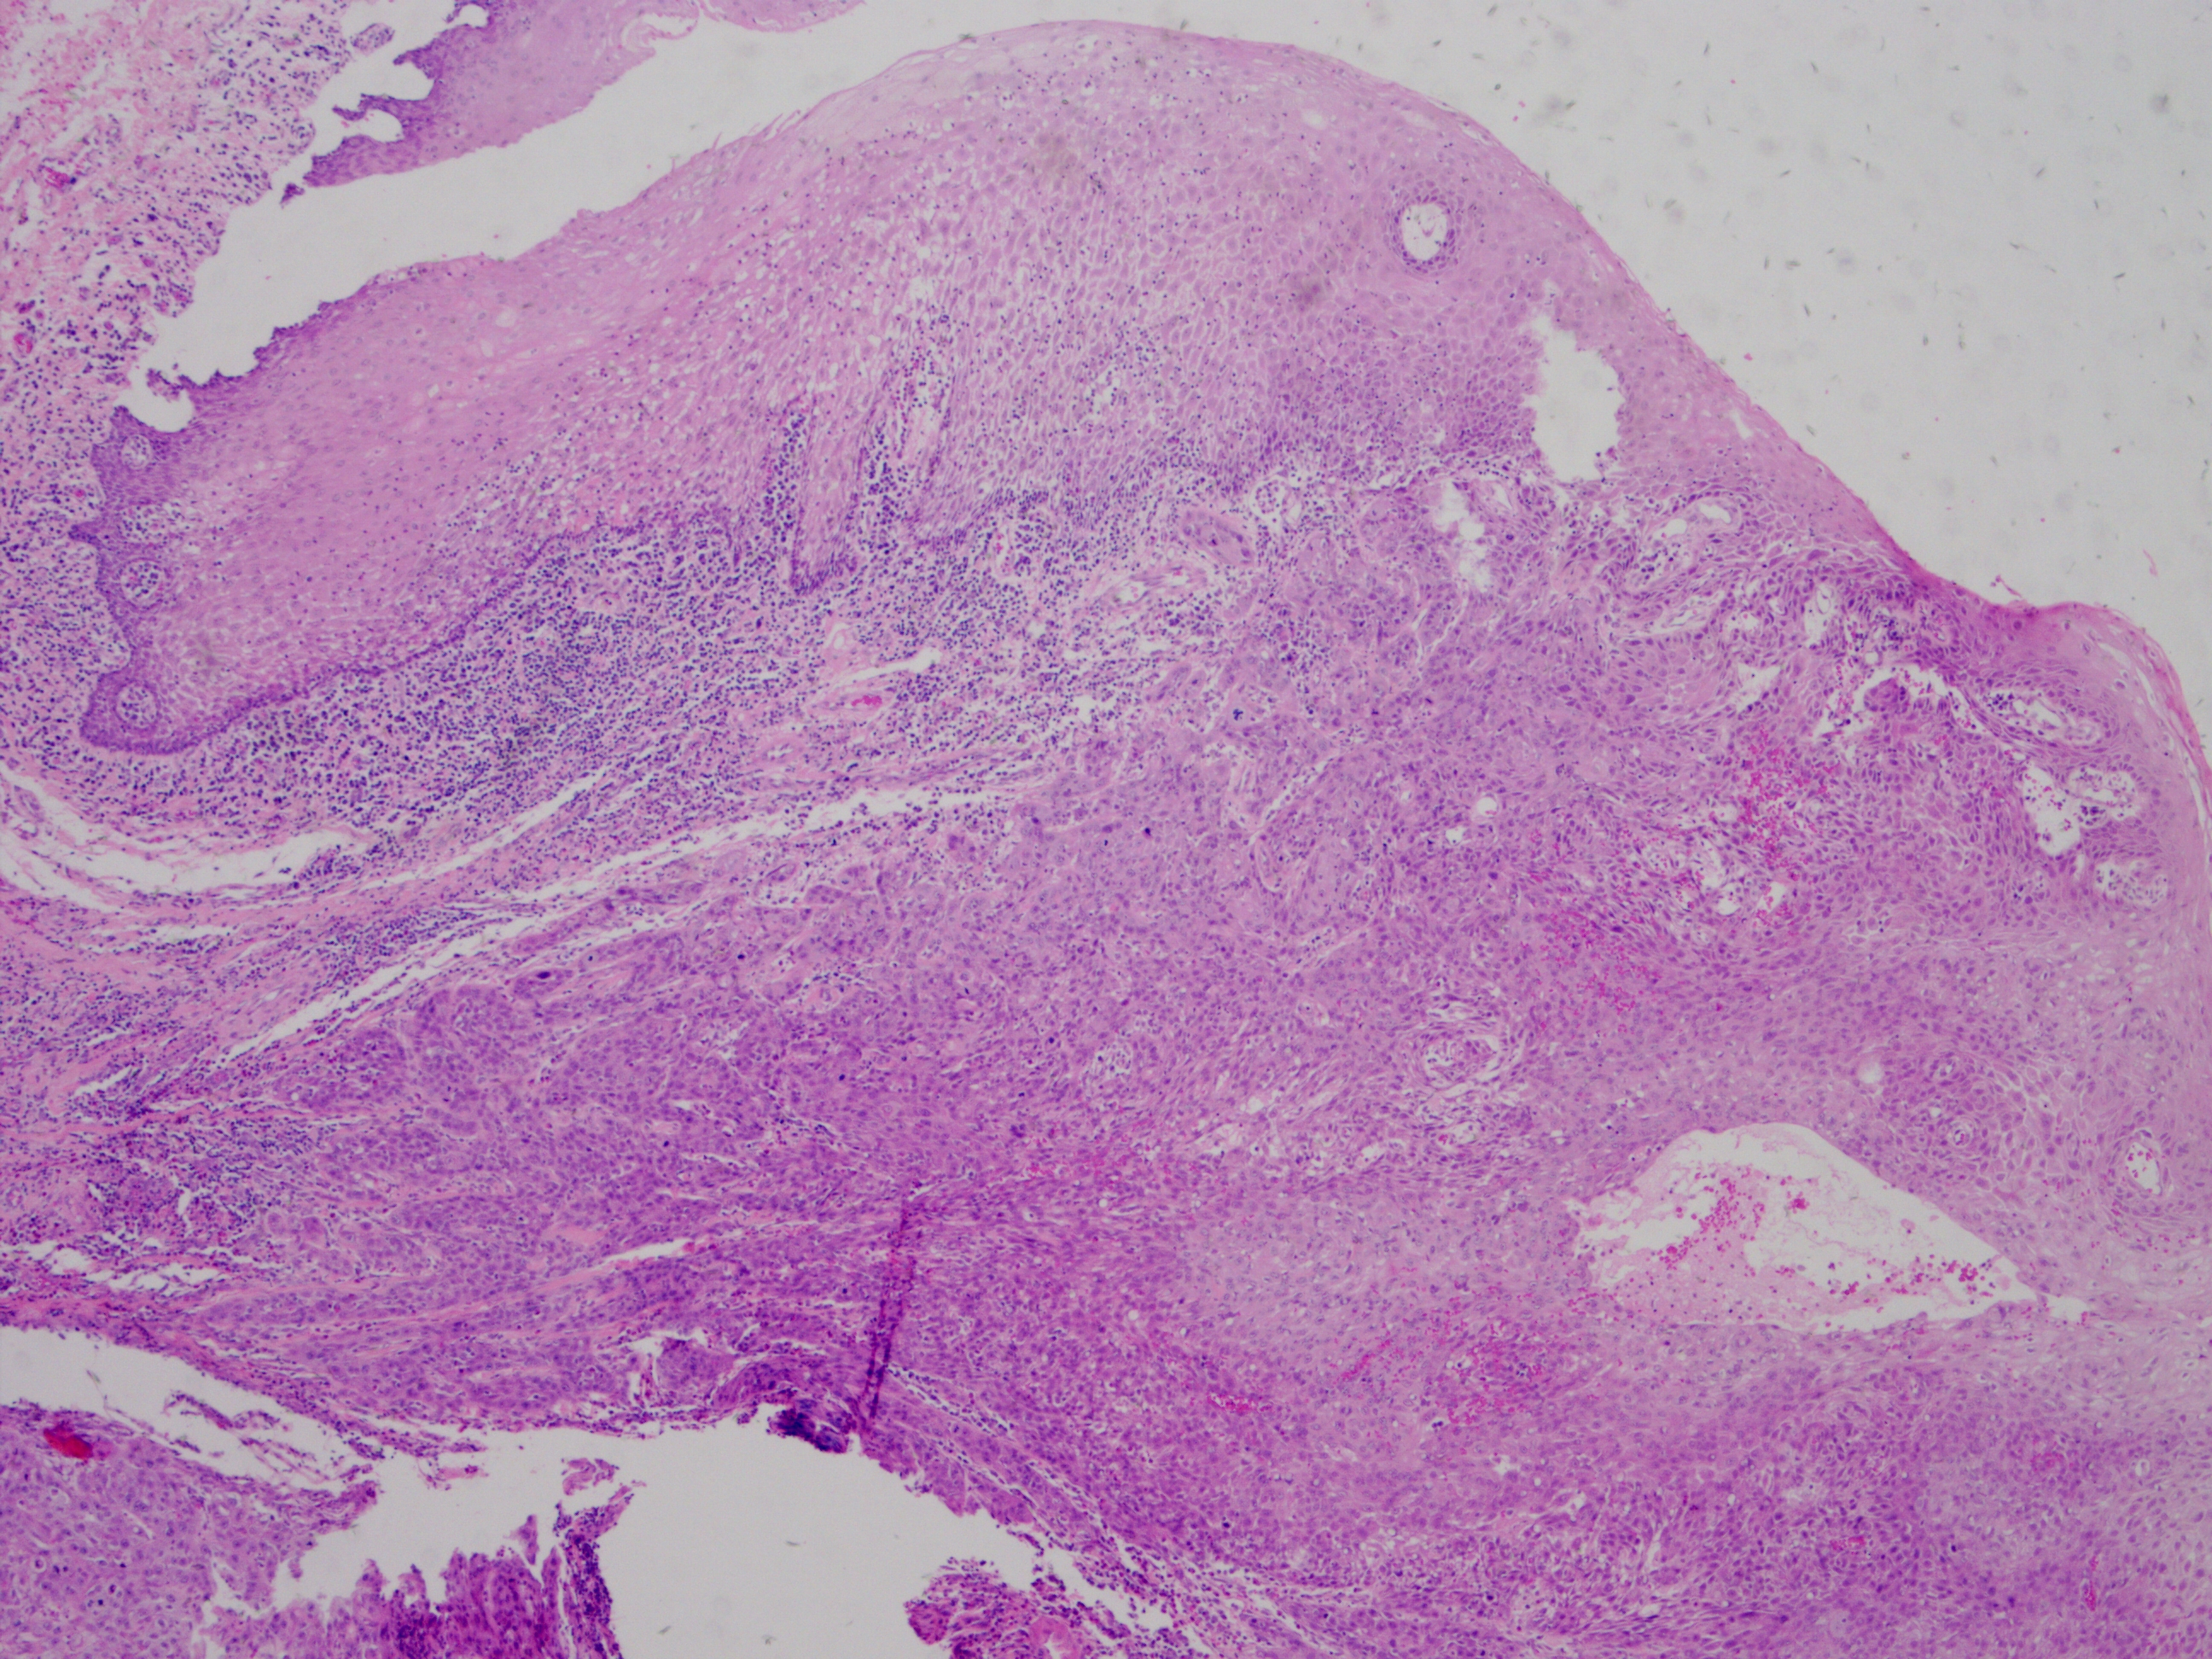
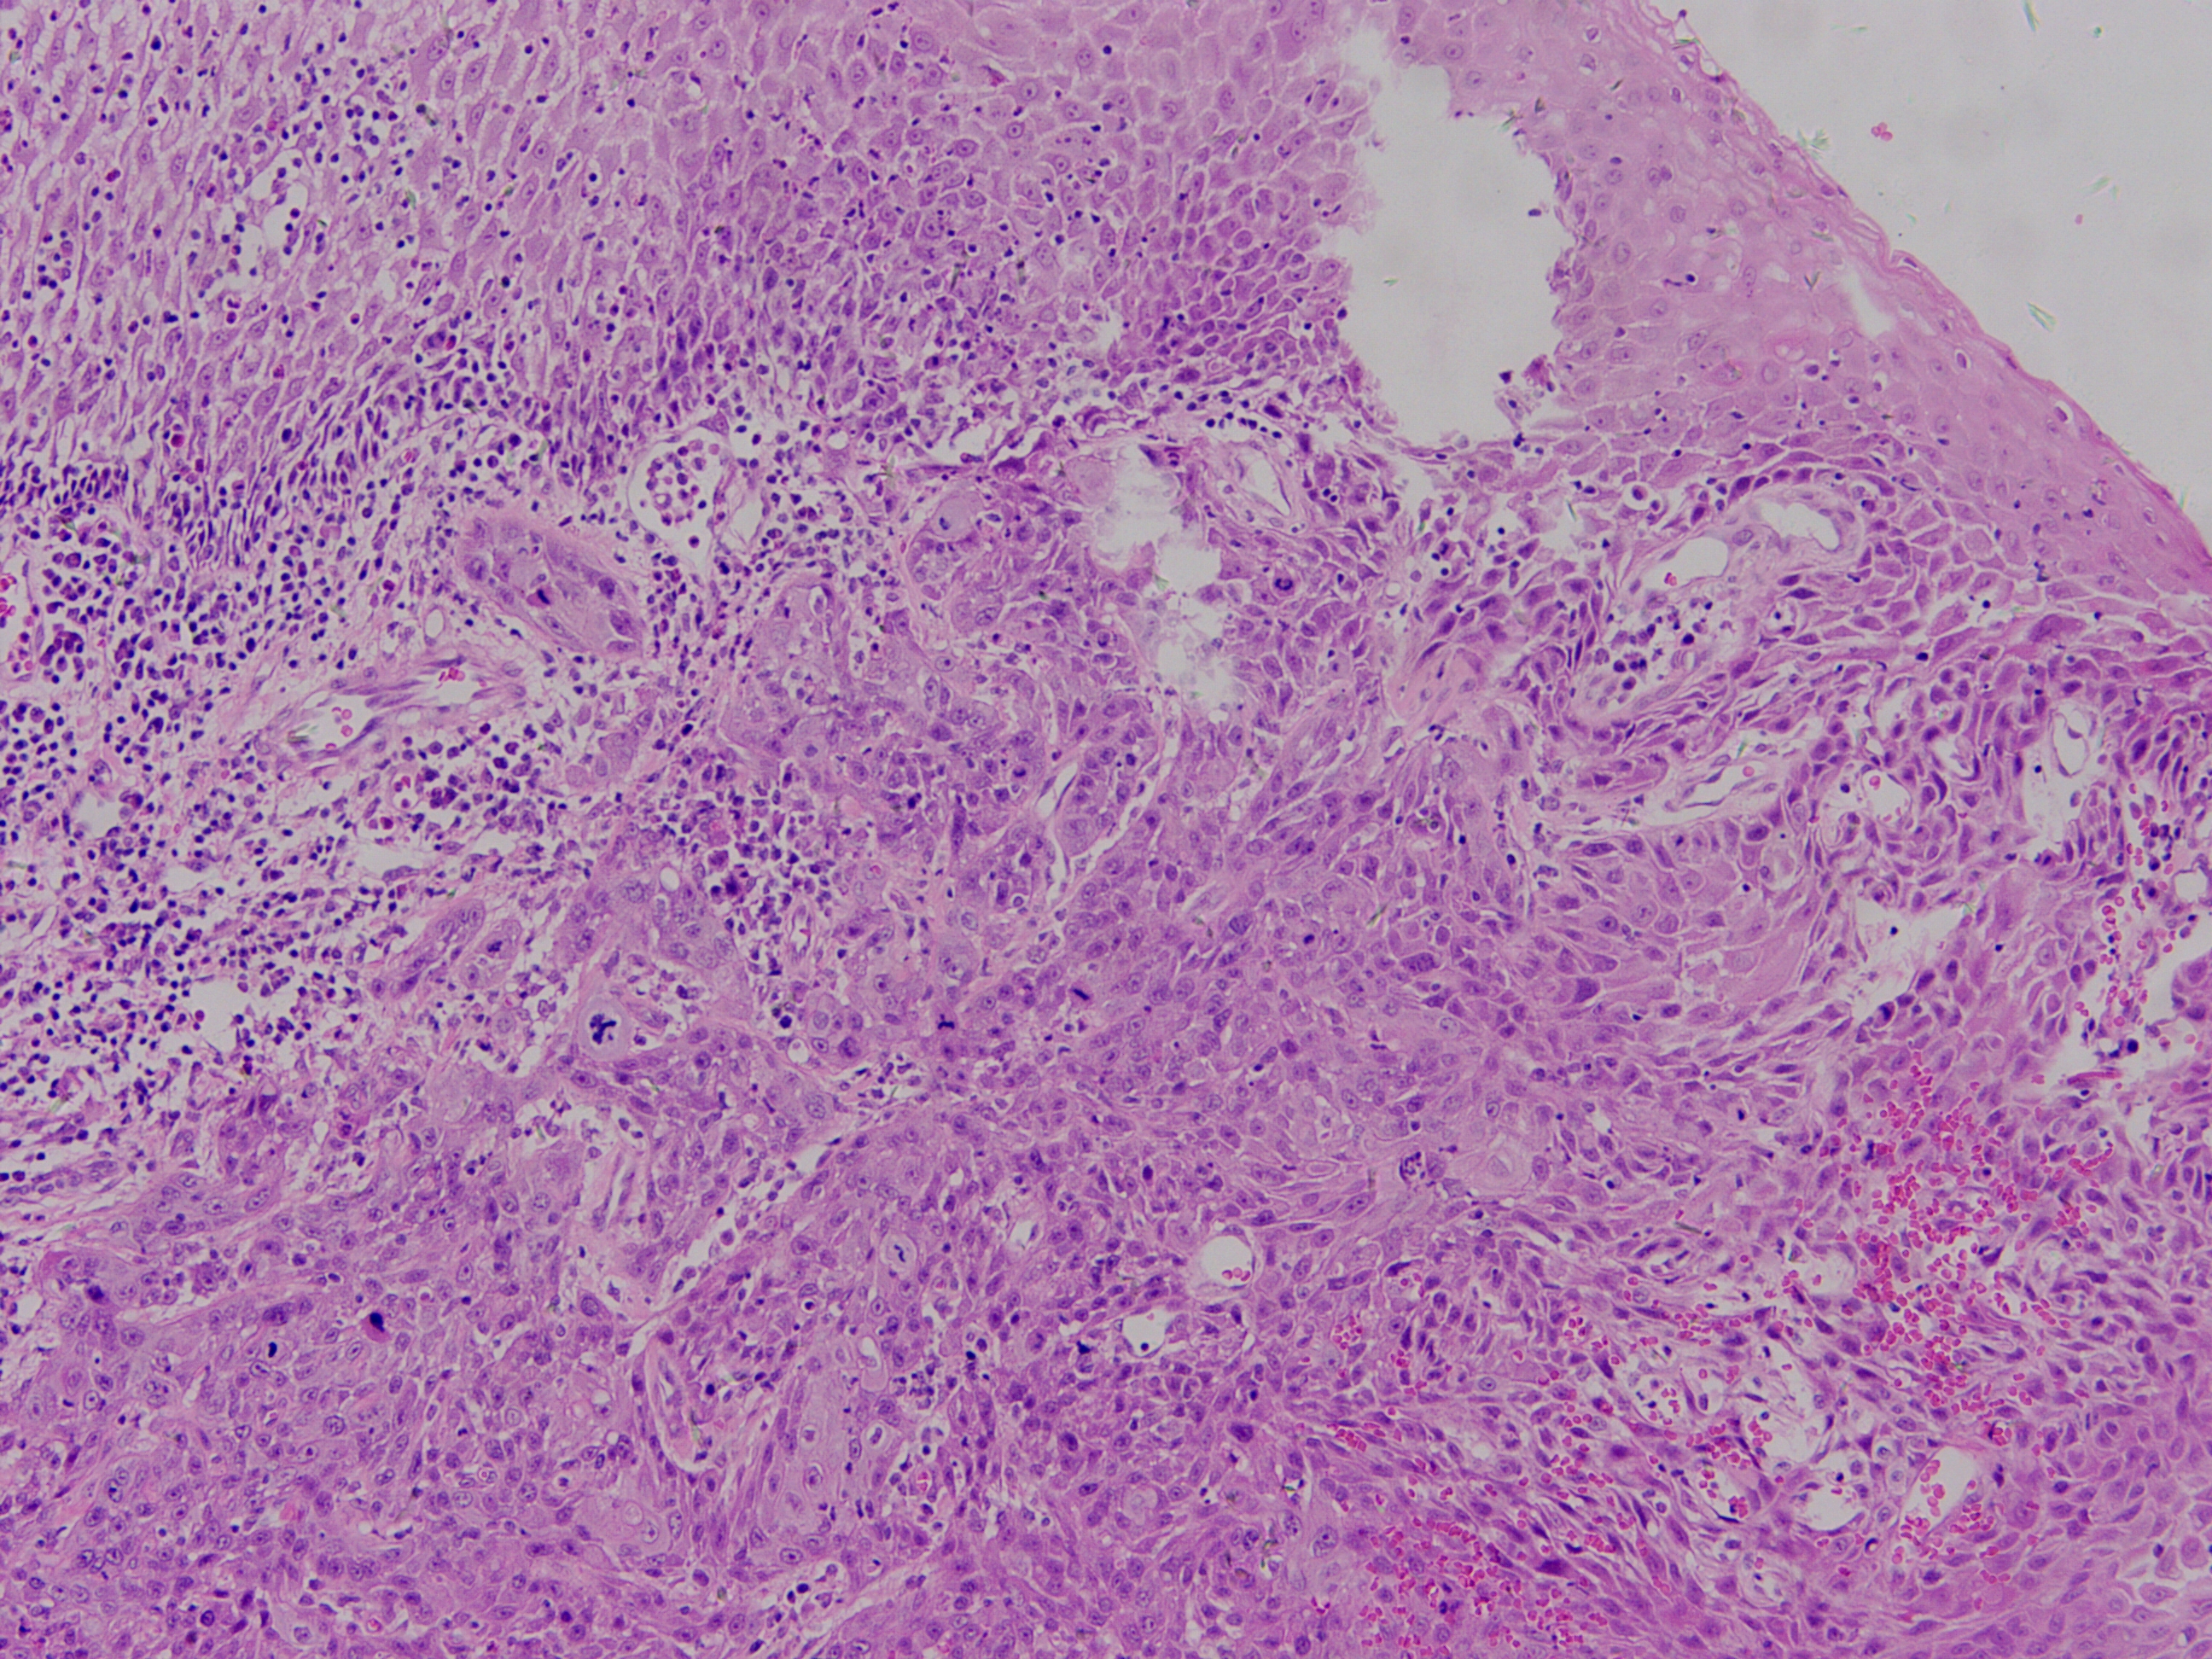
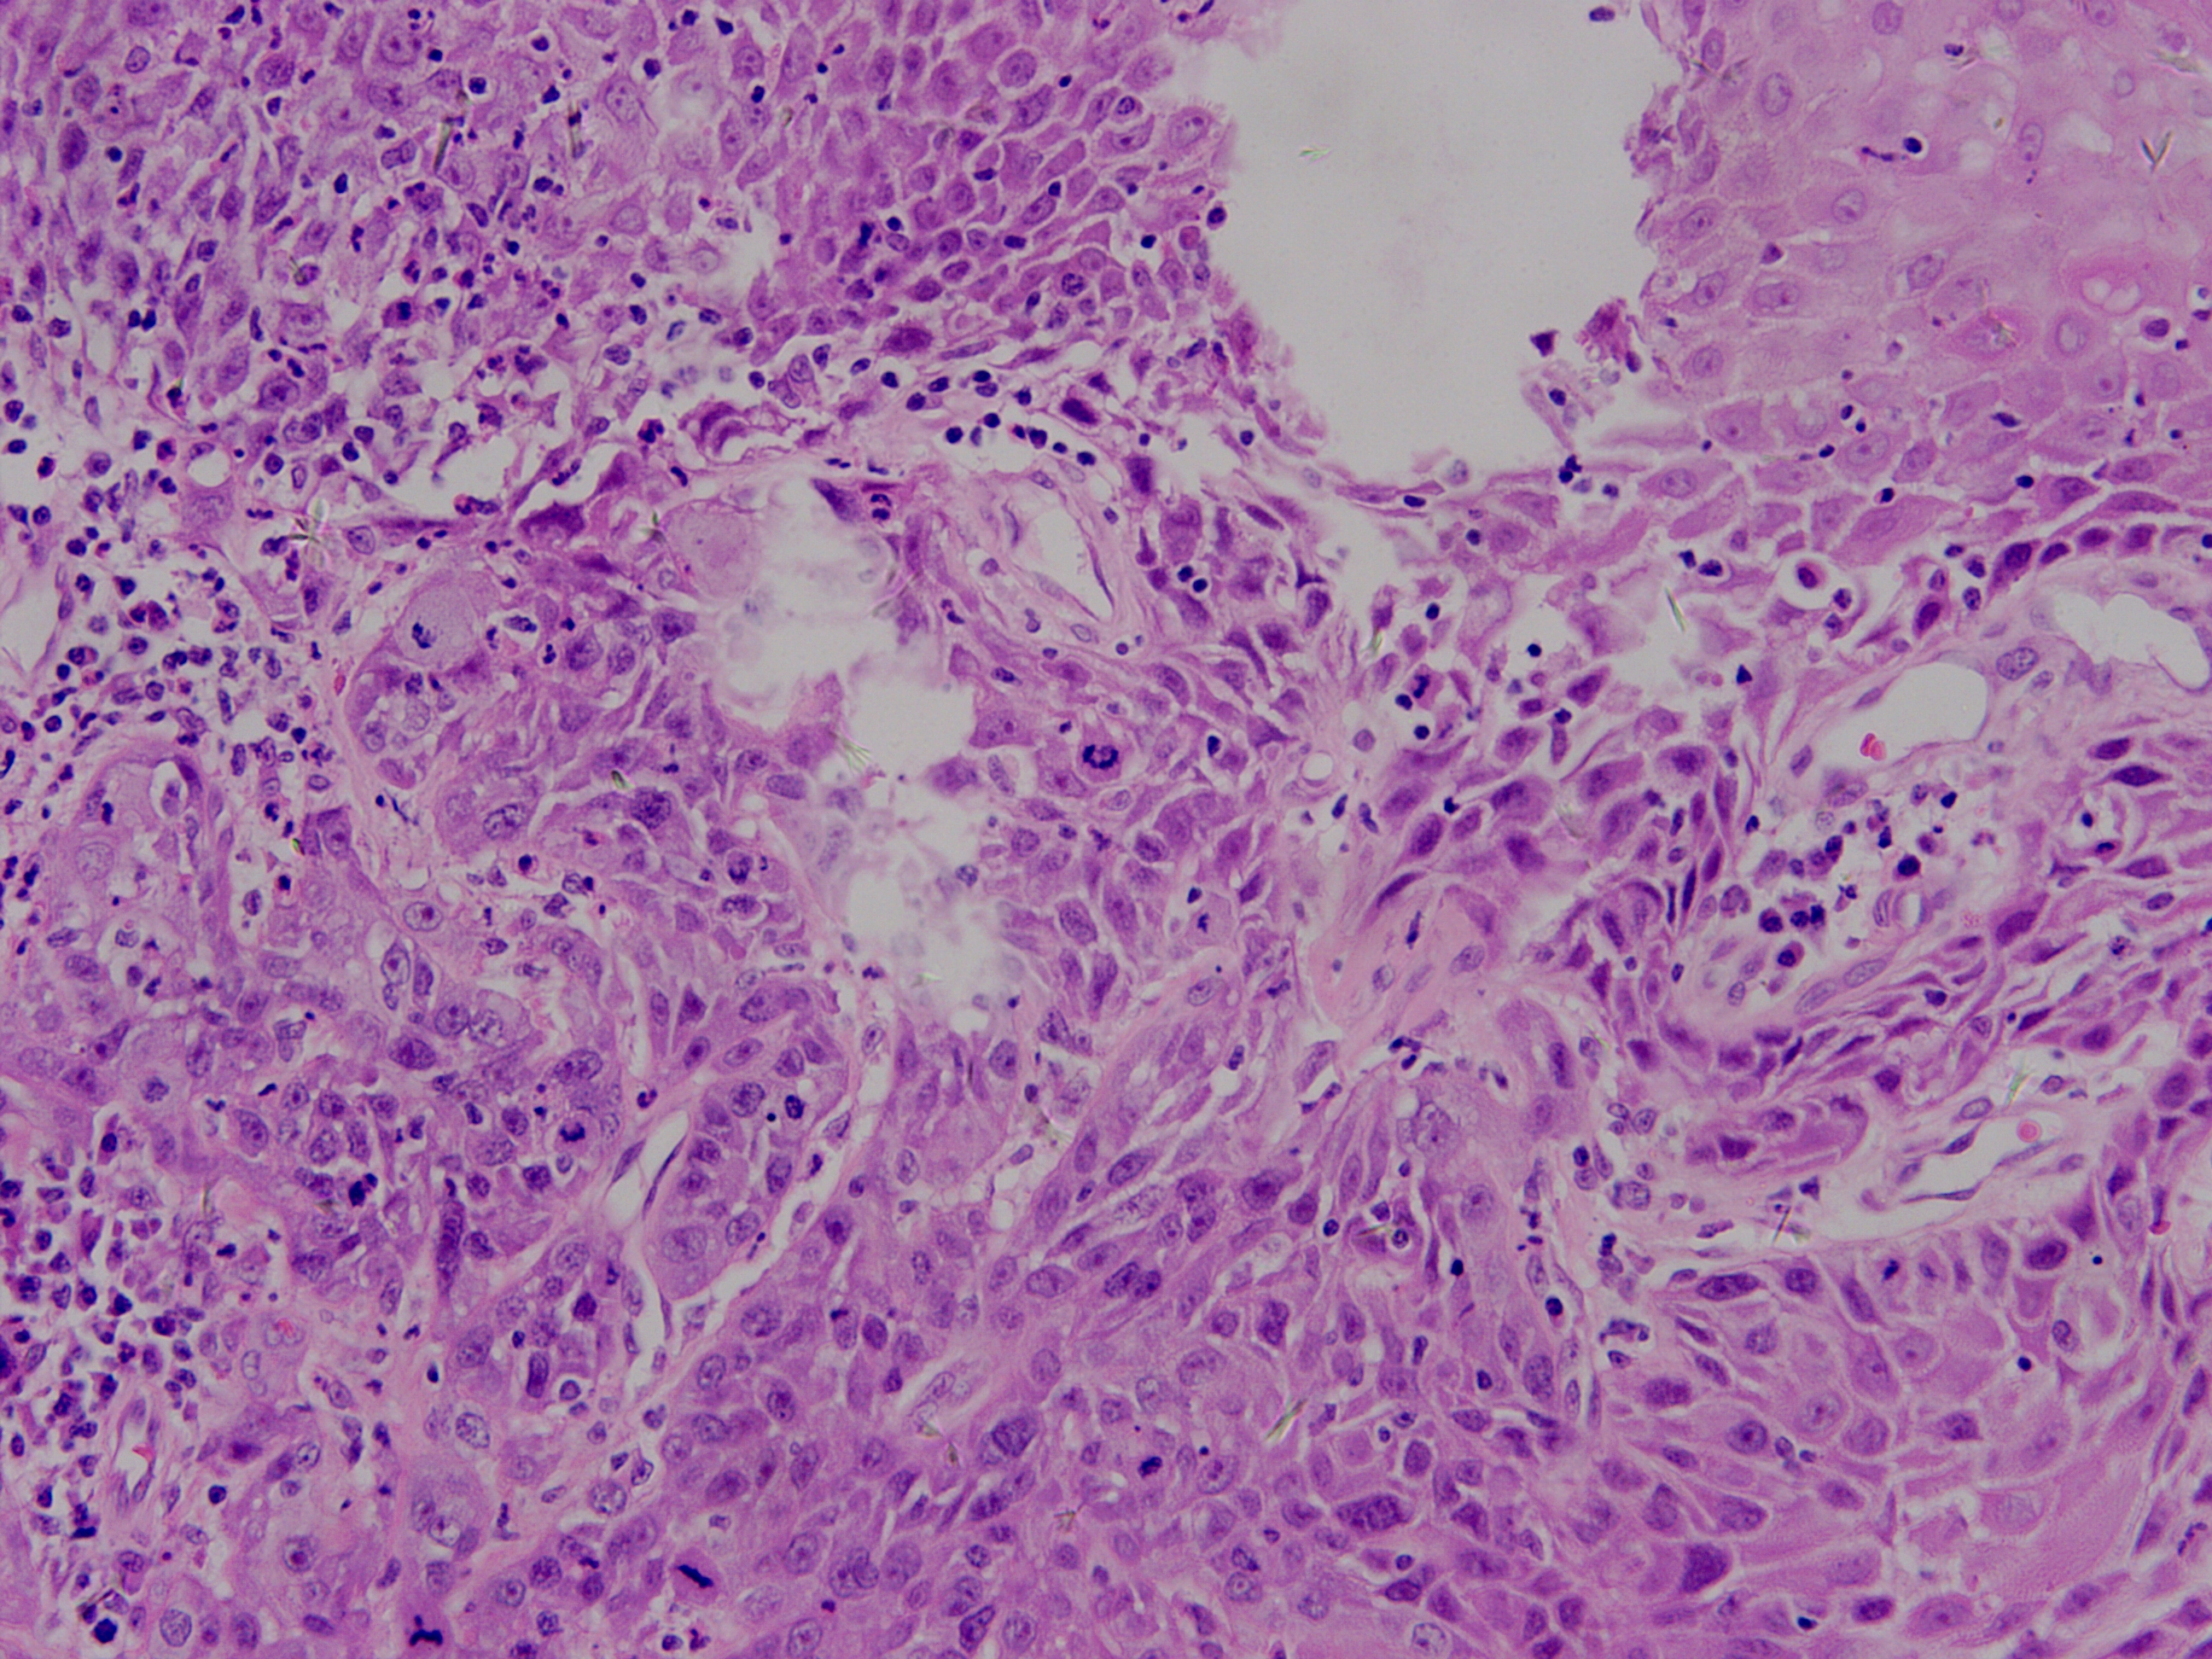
Paraffin section from the oropharynx or palate, H&E: three views of one area from the lesion at original magnifications of x40, x100 and x200, in that order.
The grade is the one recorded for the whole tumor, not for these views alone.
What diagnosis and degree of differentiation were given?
Well differentiated squamous cell carcinoma.